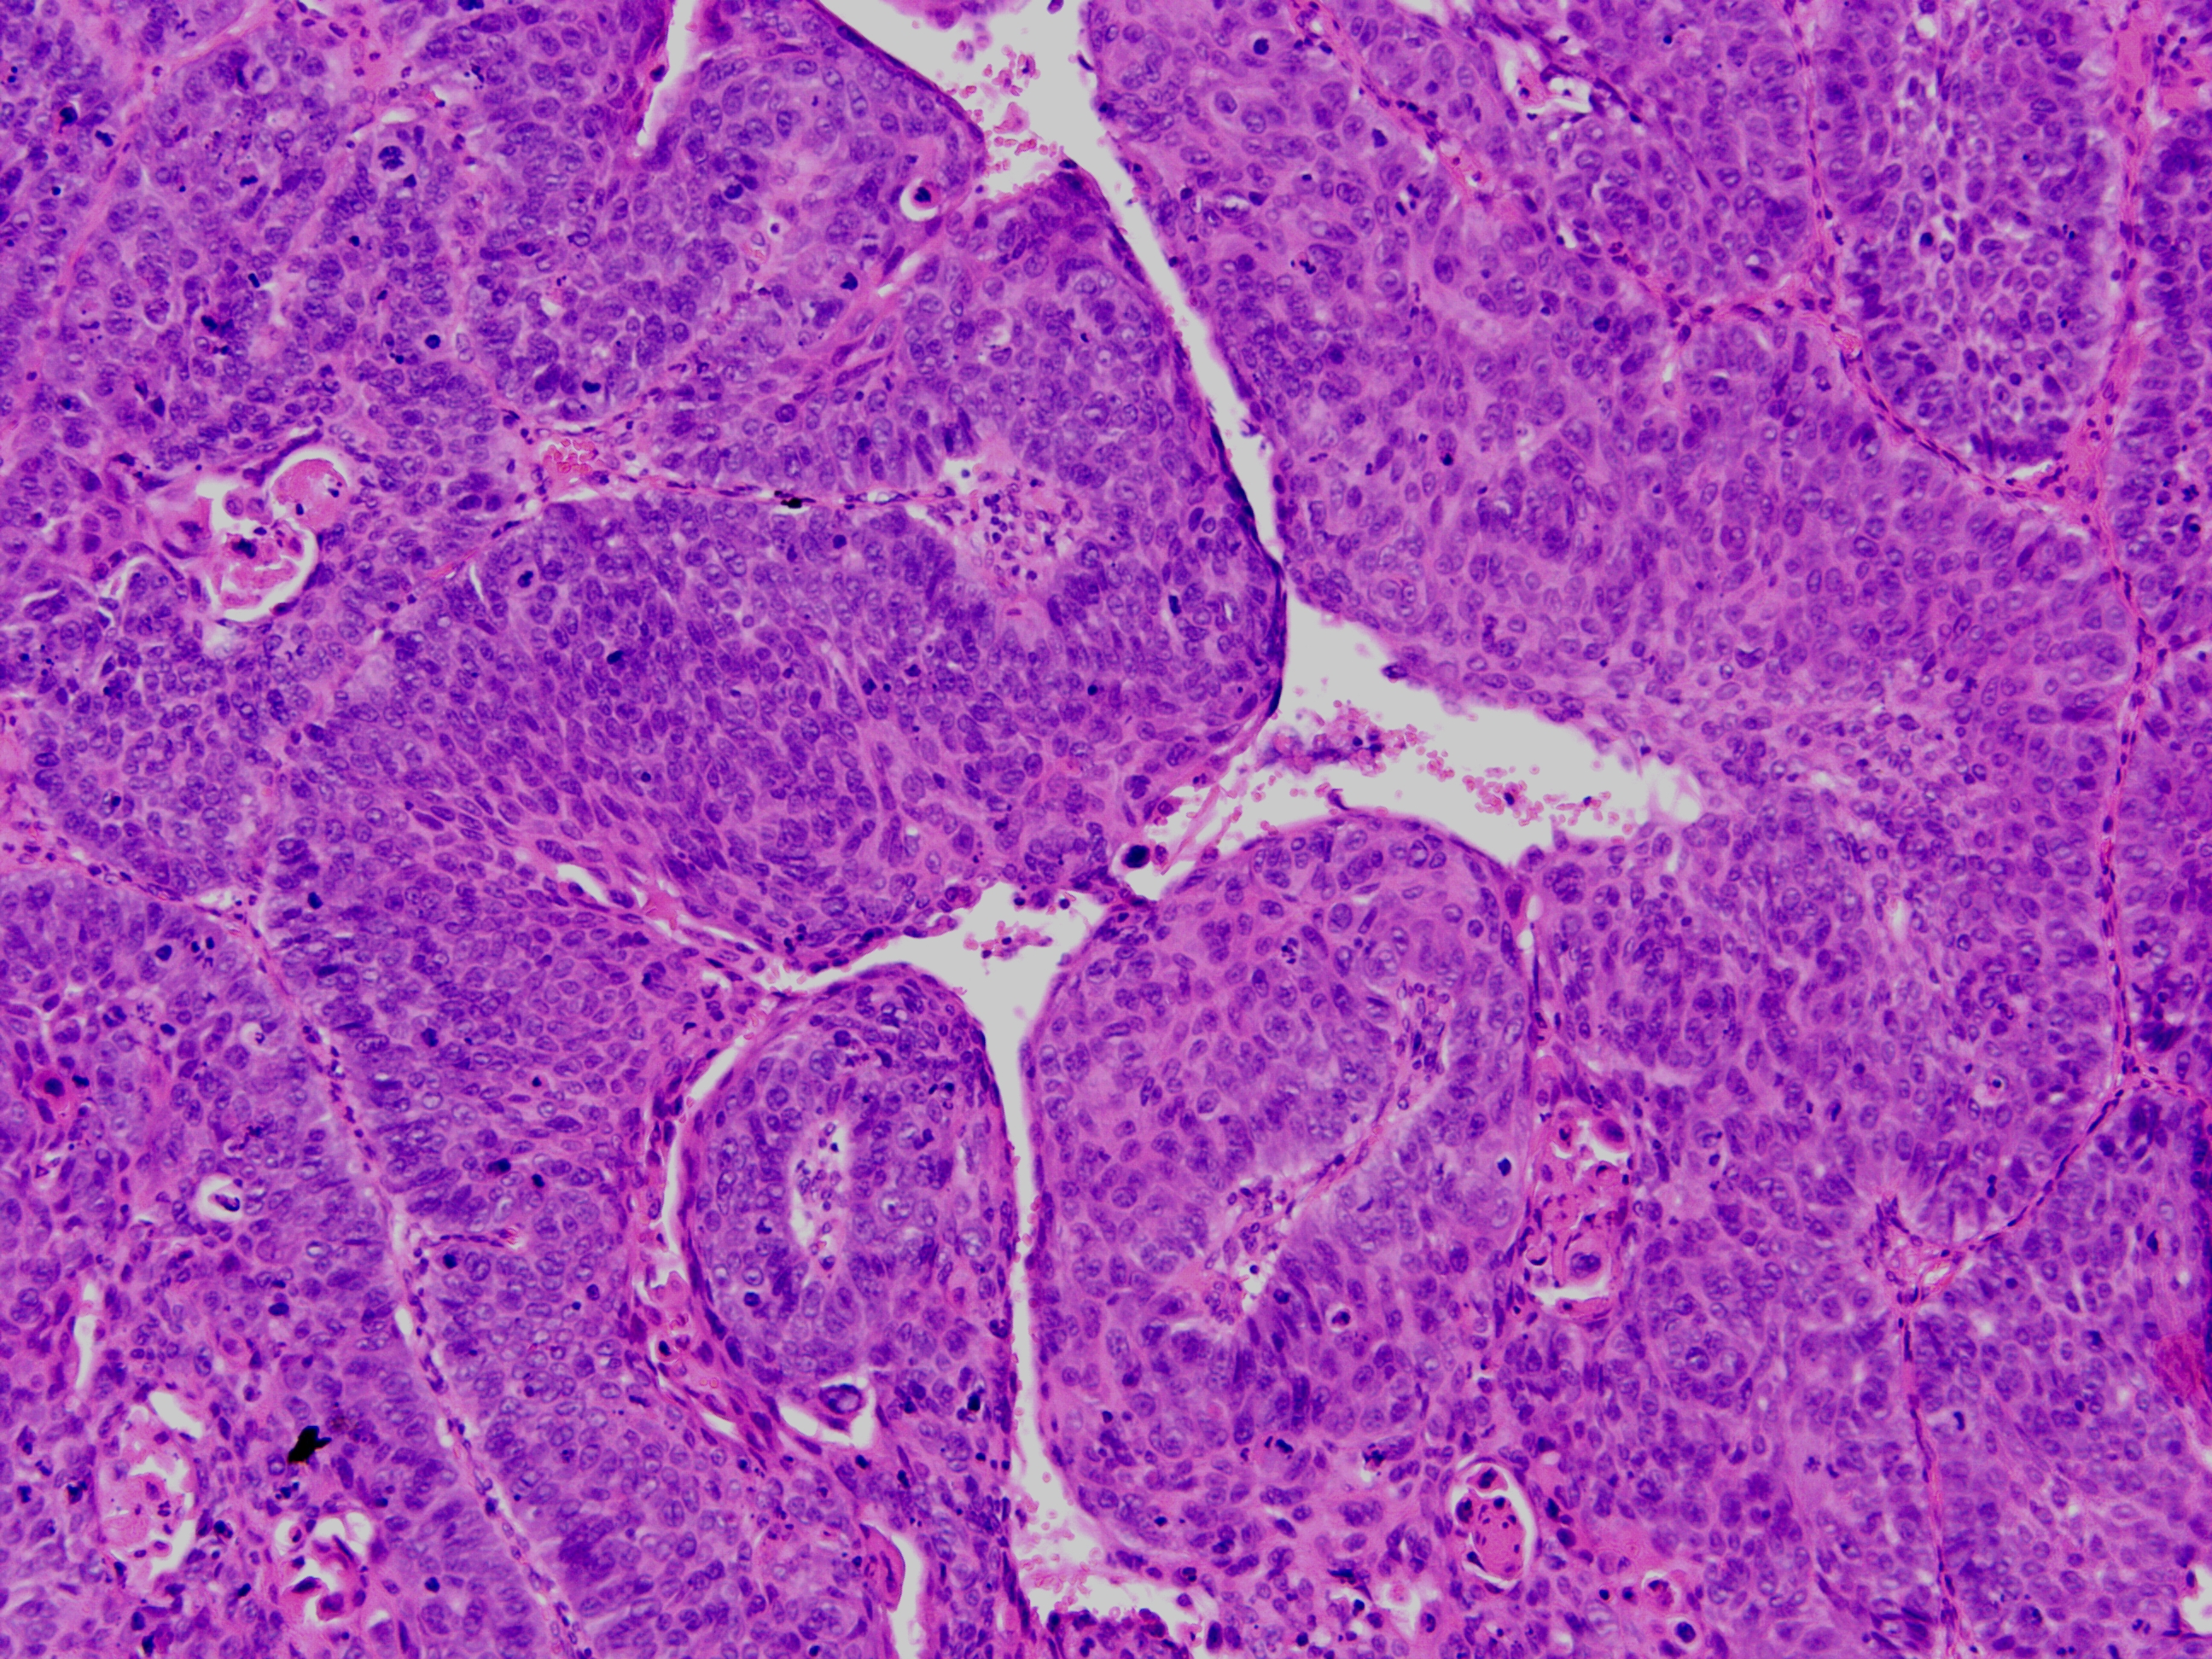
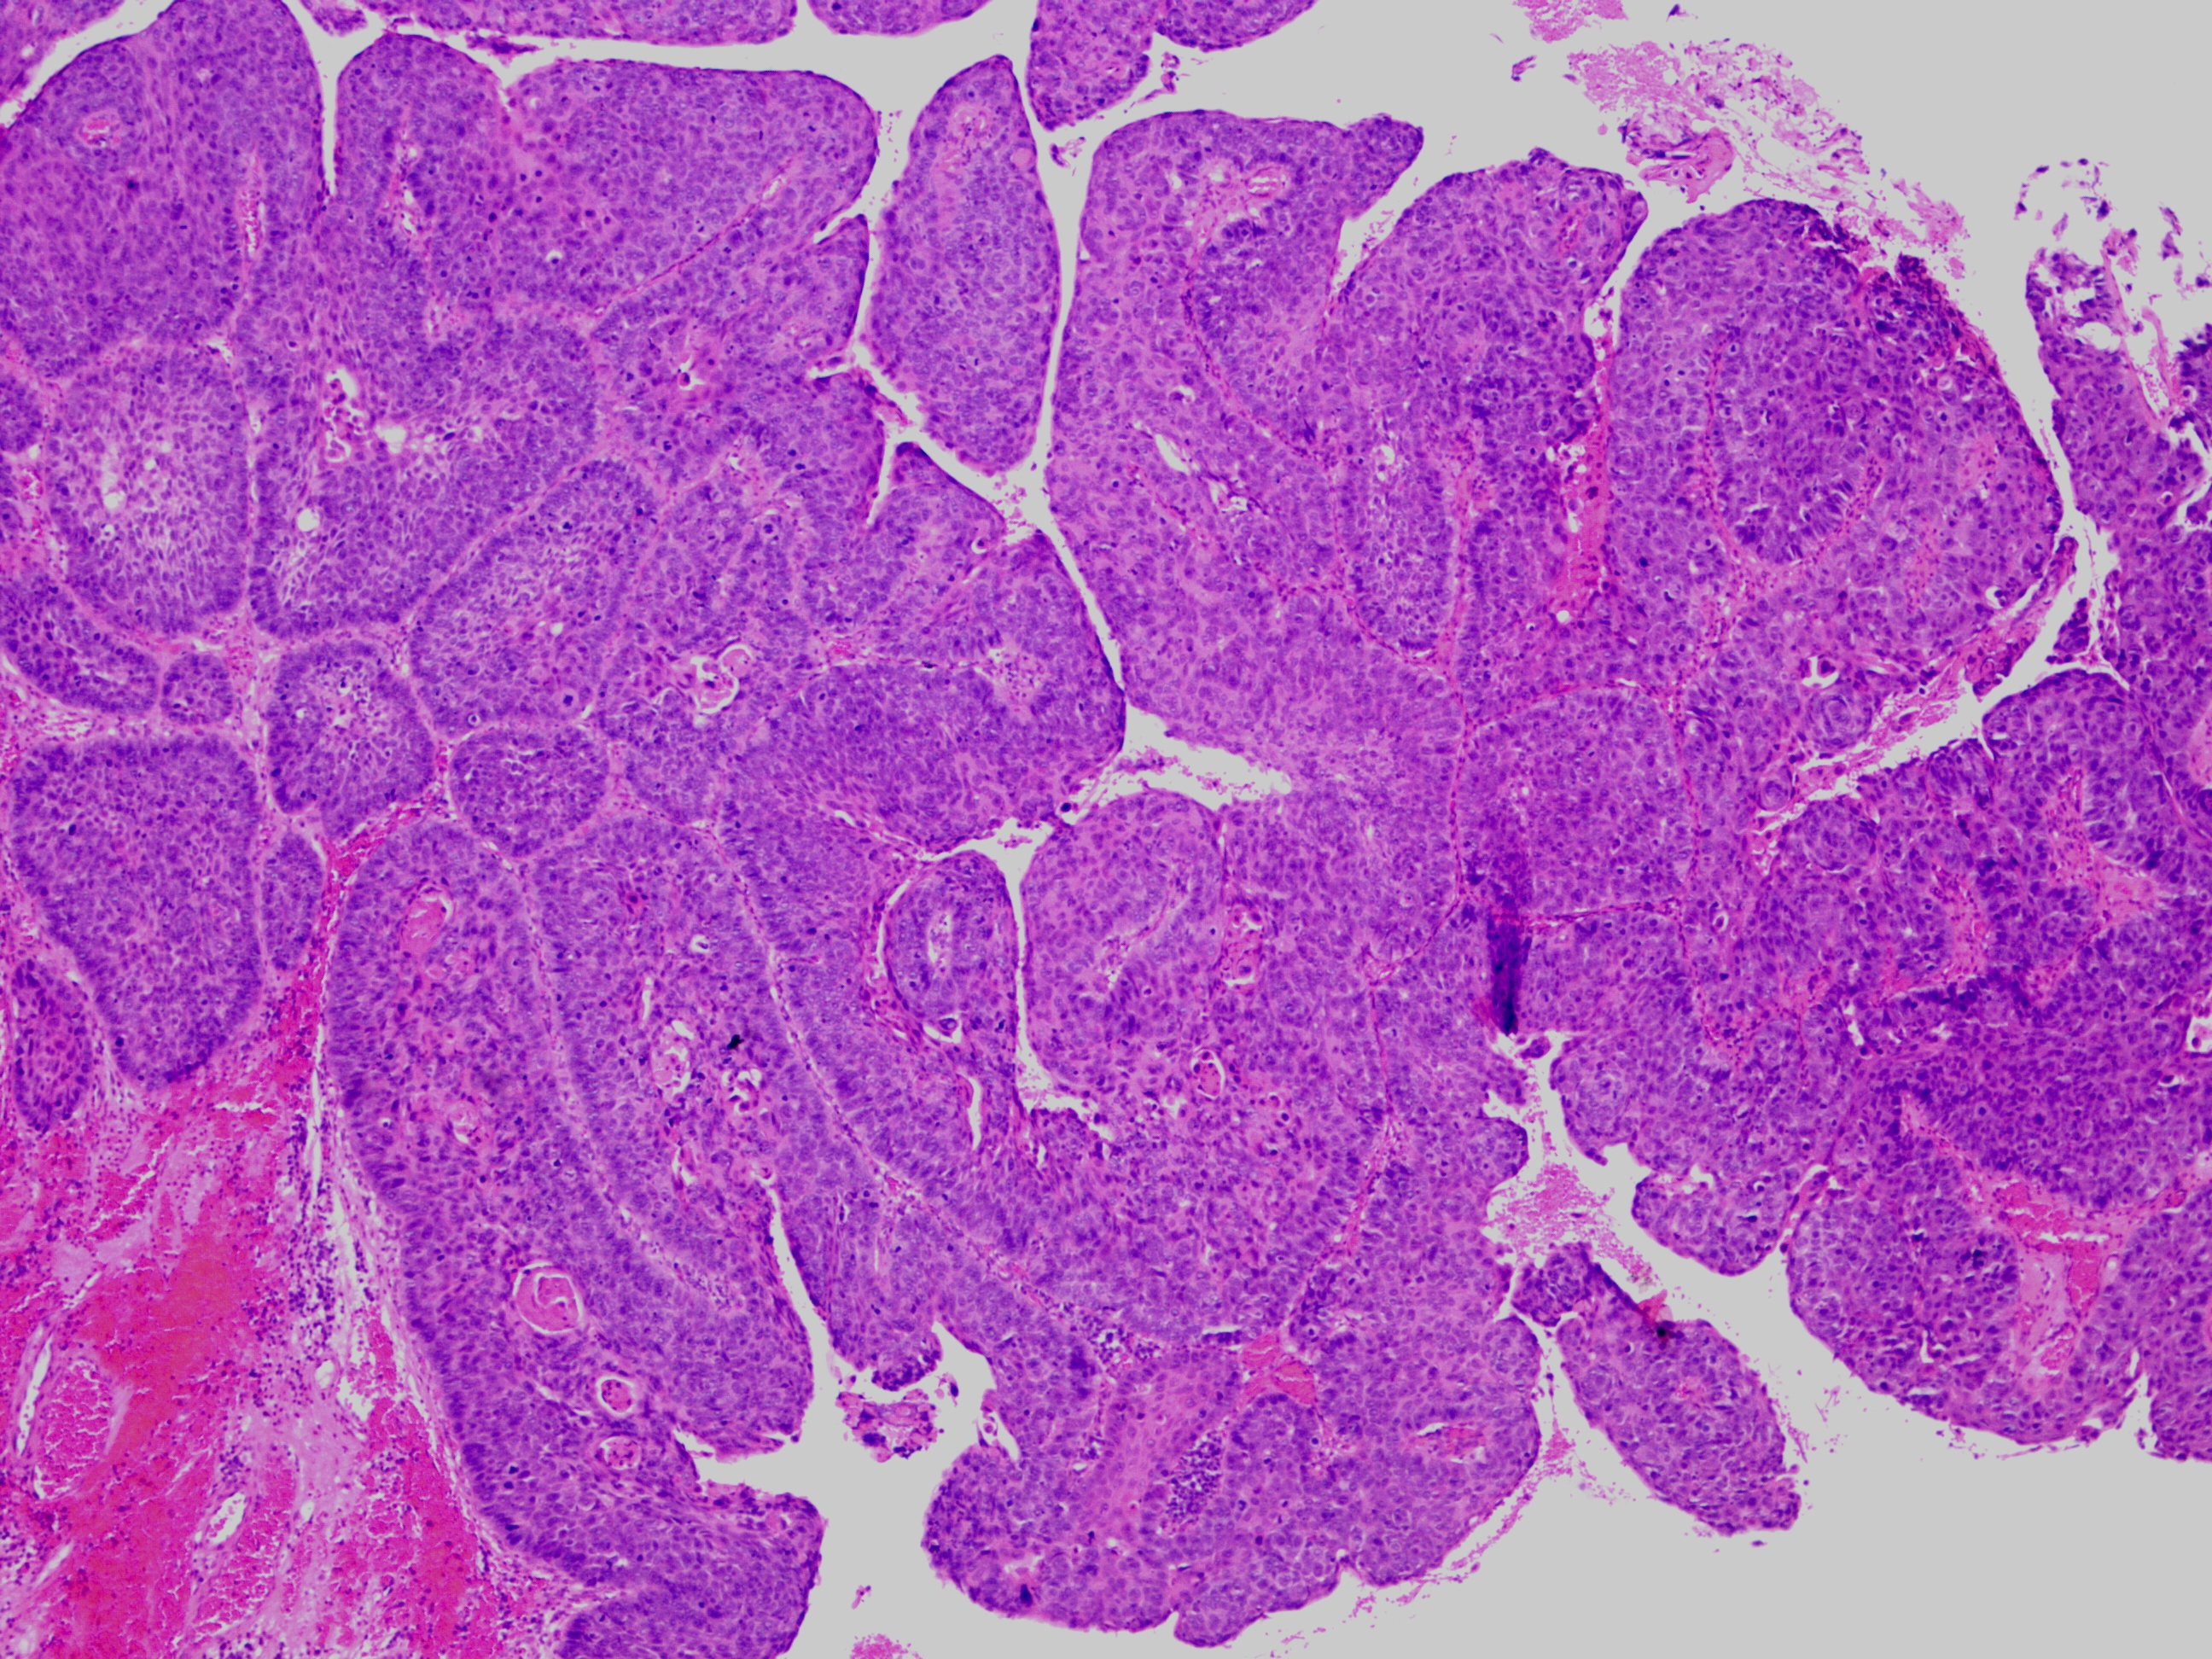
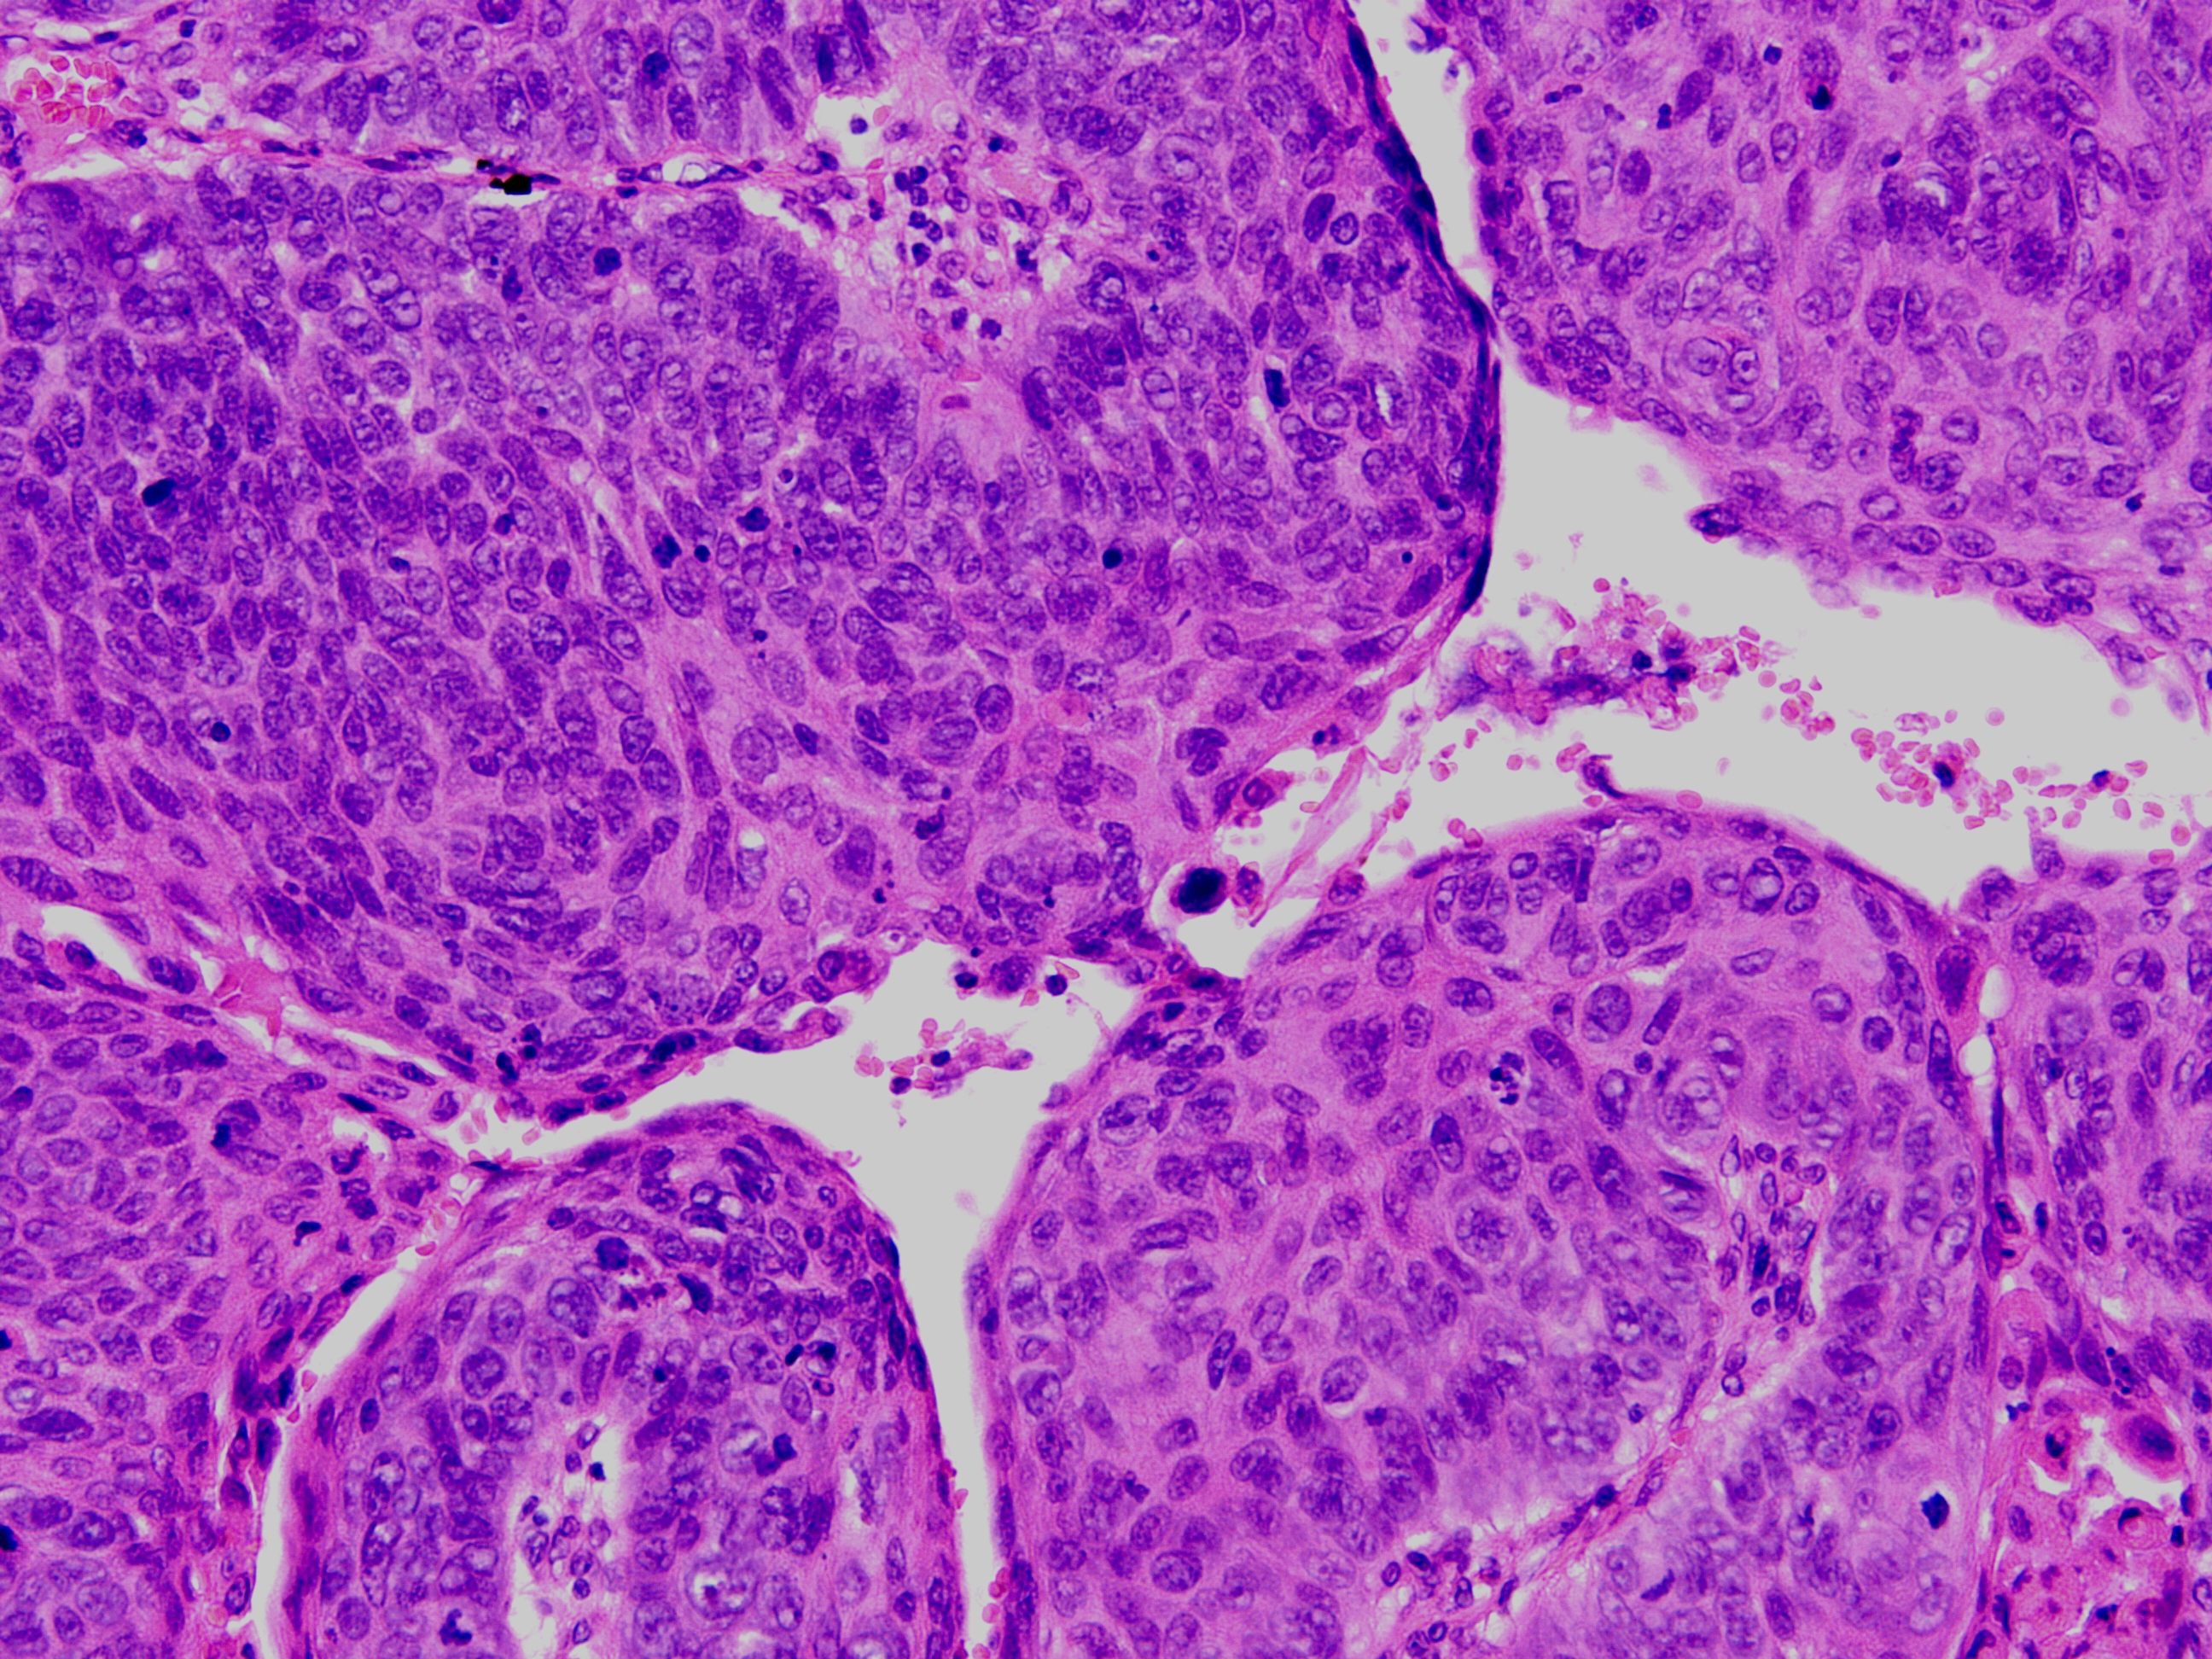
H&E-stained tissue from a patient who had surgery for a lesion of the oropharynx or palate. The photos show the tumor core at total magnifications of 100×, 40× and 200×, in that order.
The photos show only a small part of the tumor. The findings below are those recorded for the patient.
Diagnosis: squamous cell carcinoma
Vascular invasion: not noted
Perineural invasion: not noted
Lymph node metastasis: not noted
Surgical margin: clear of tumor